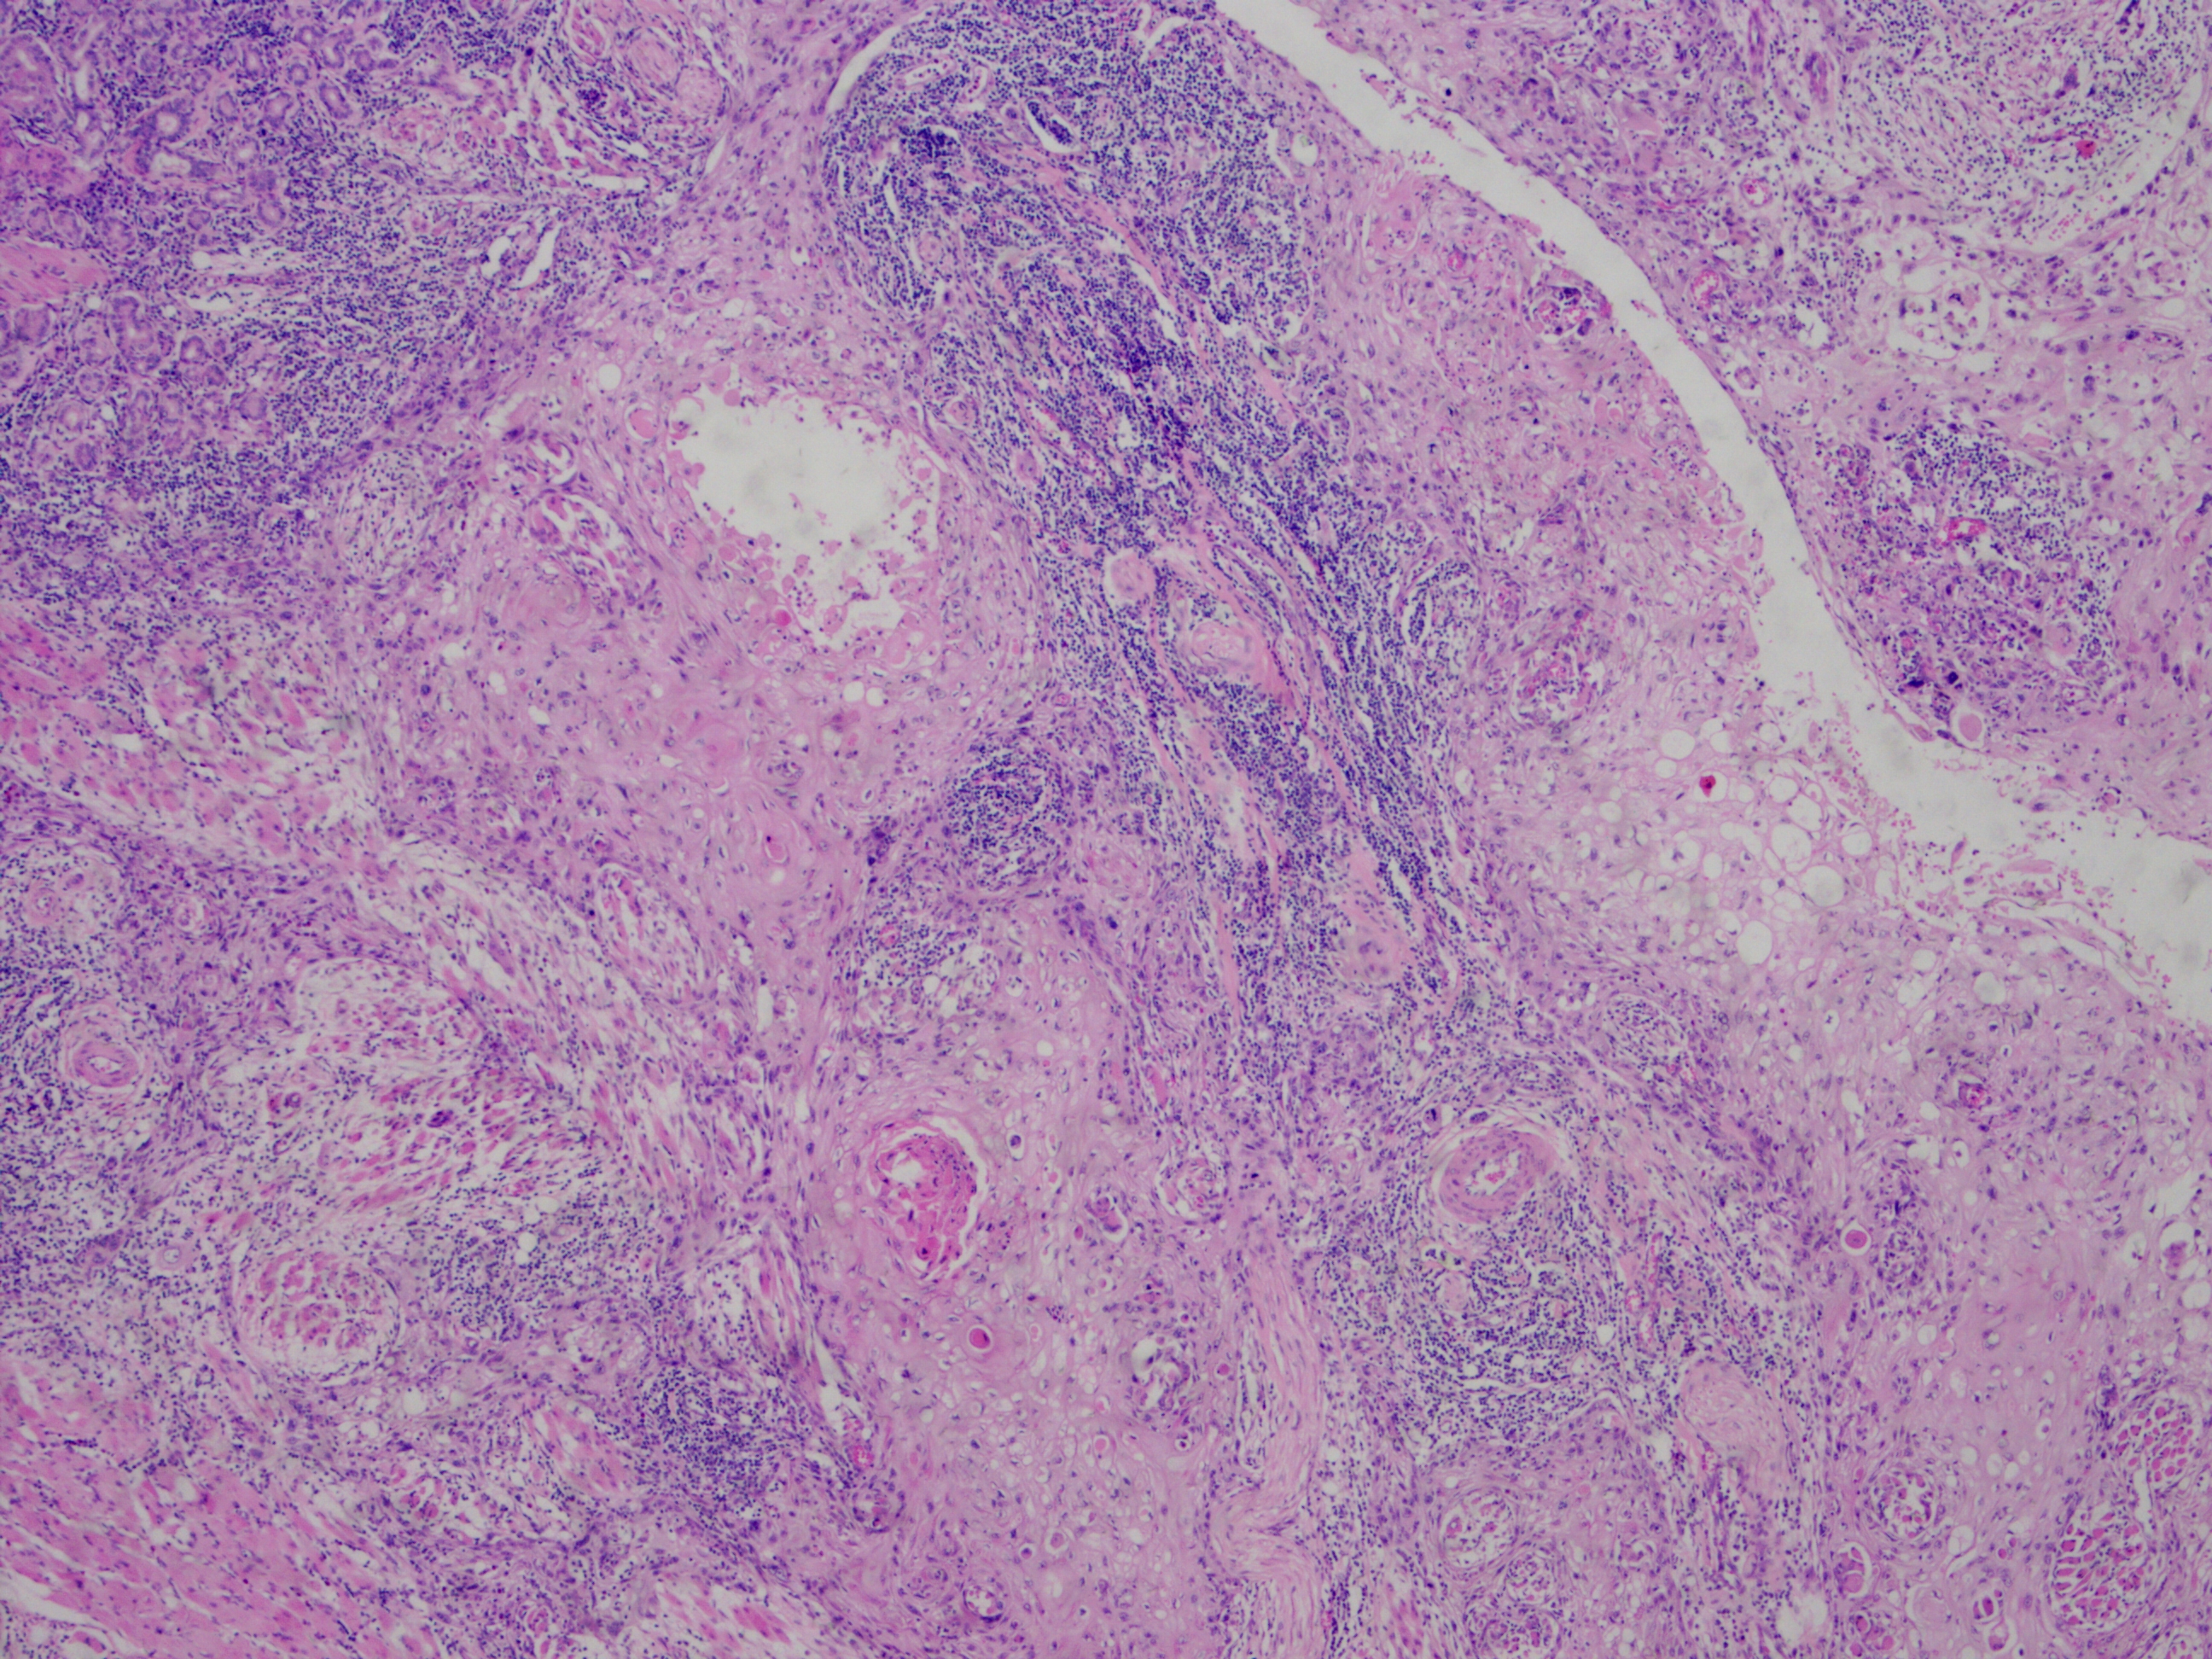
(H&E, original magnification ×40)
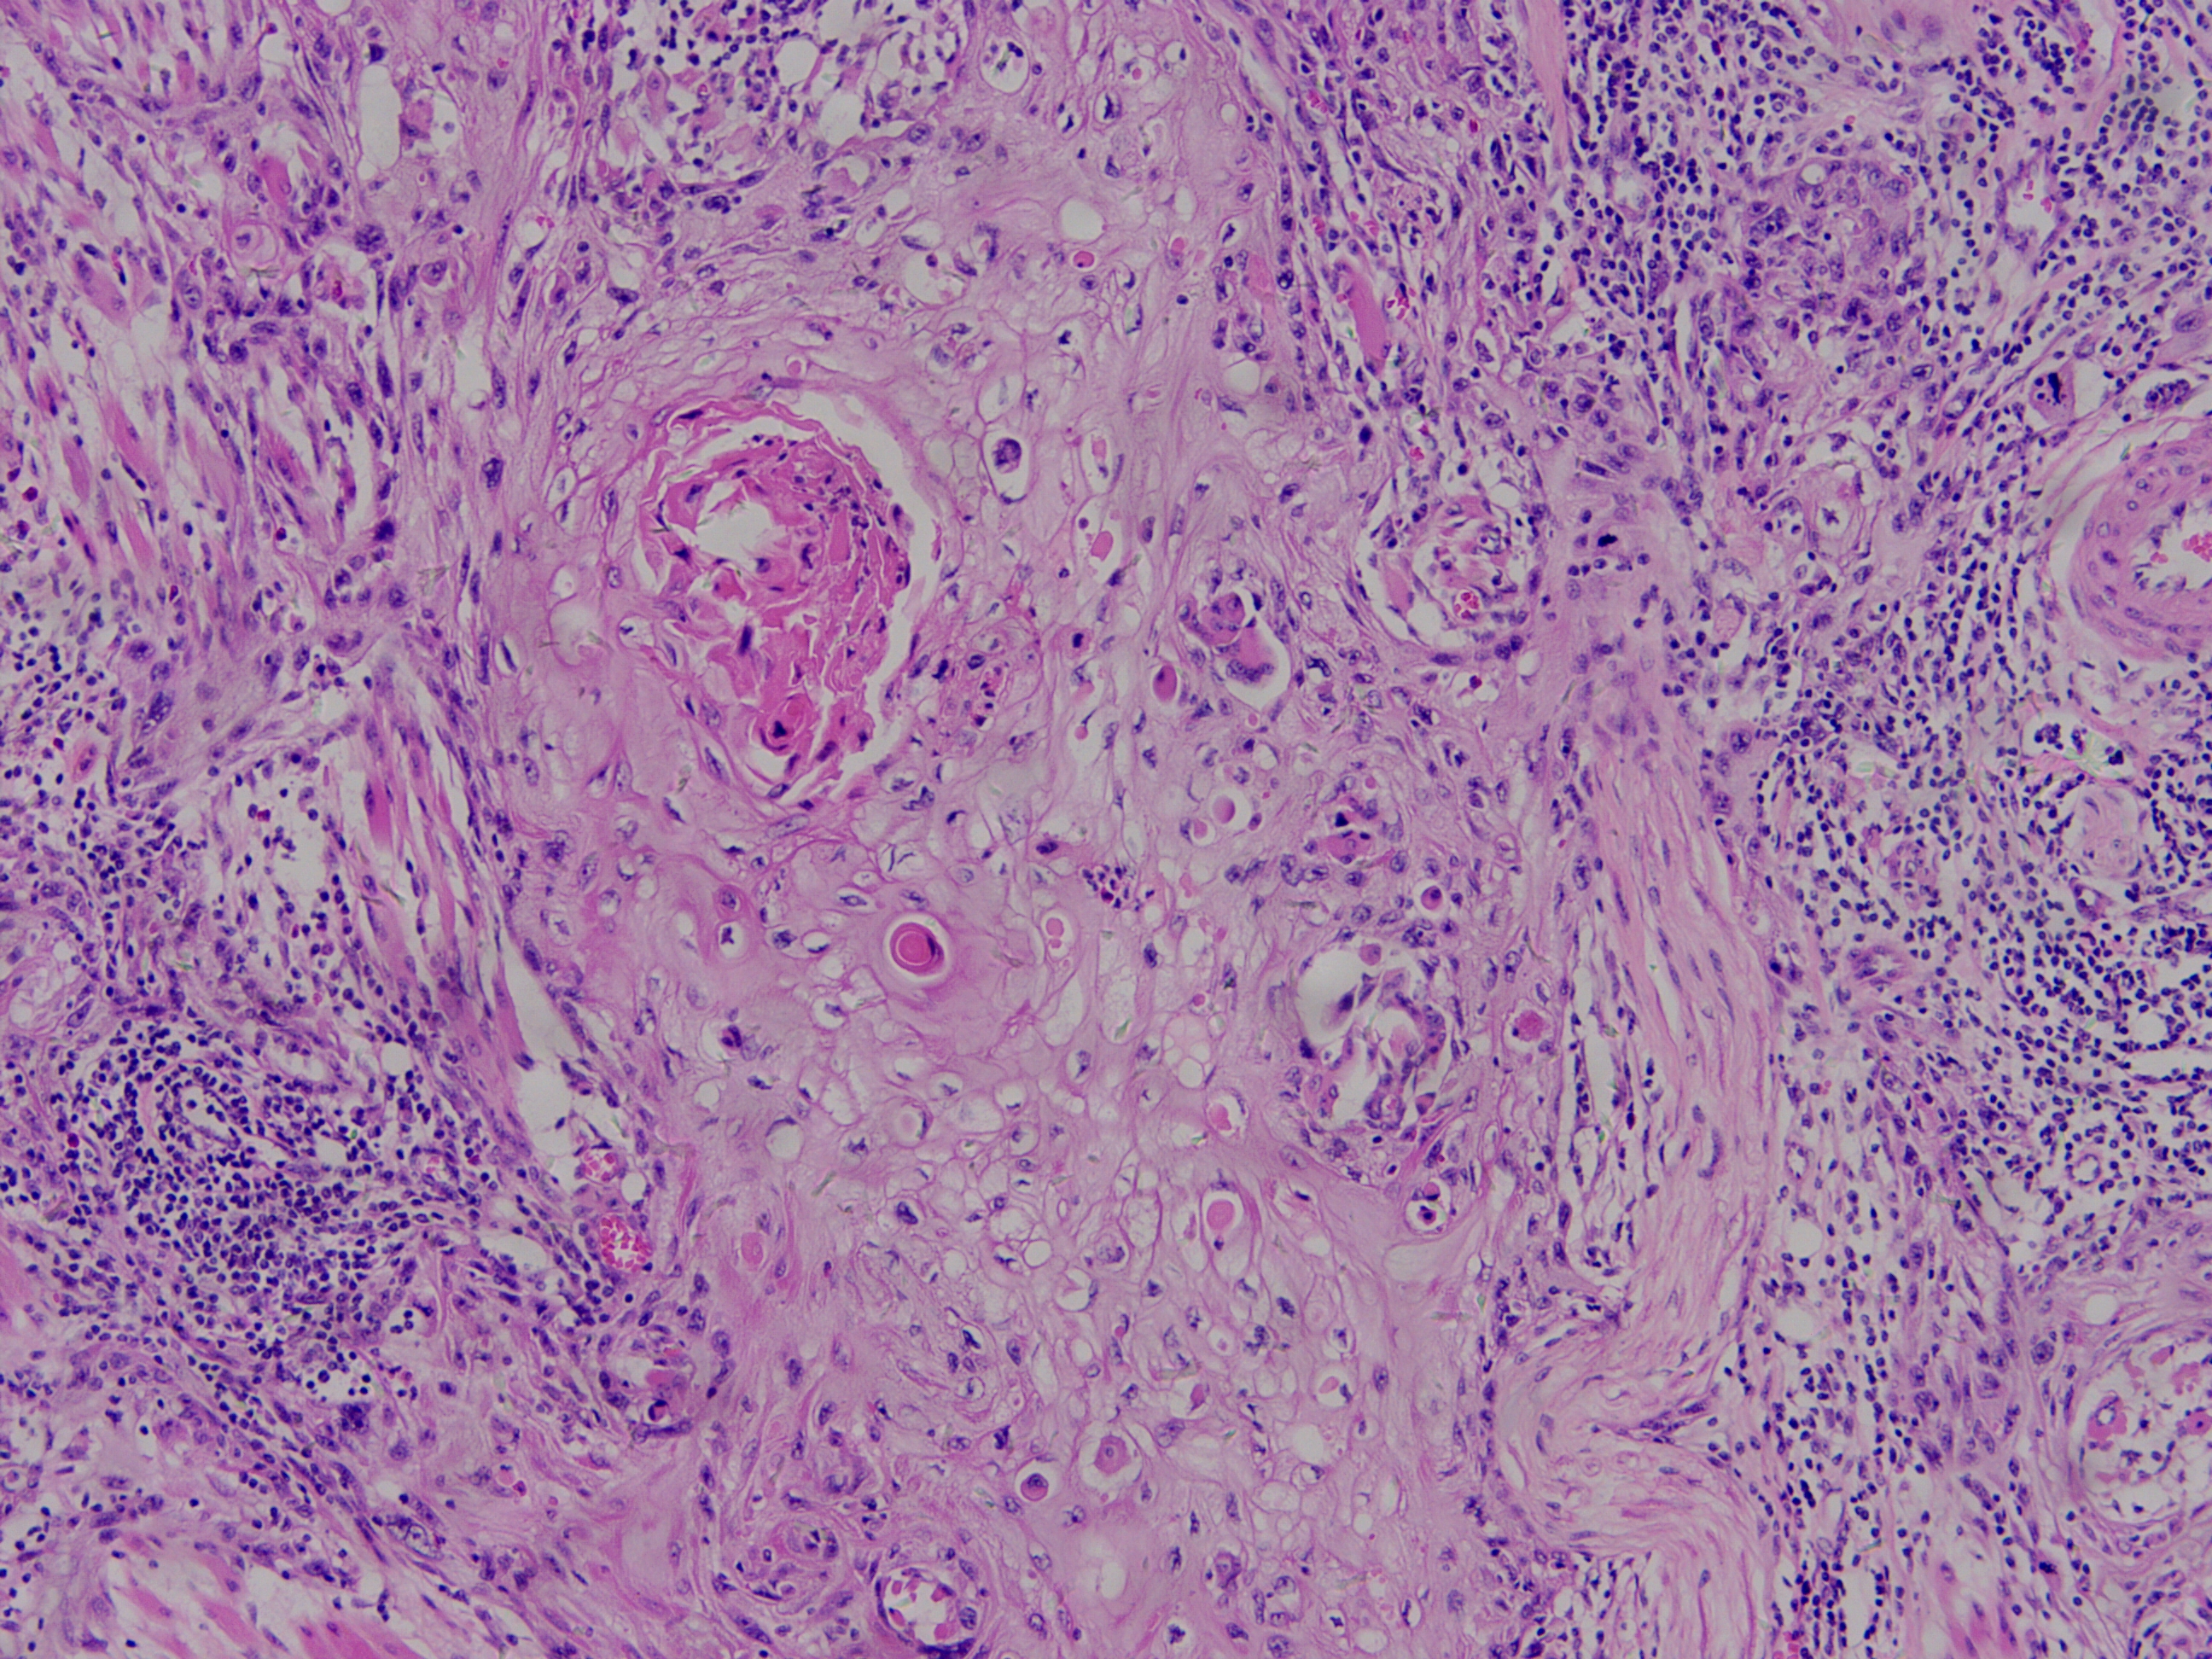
(H&E, original magnification ×100)
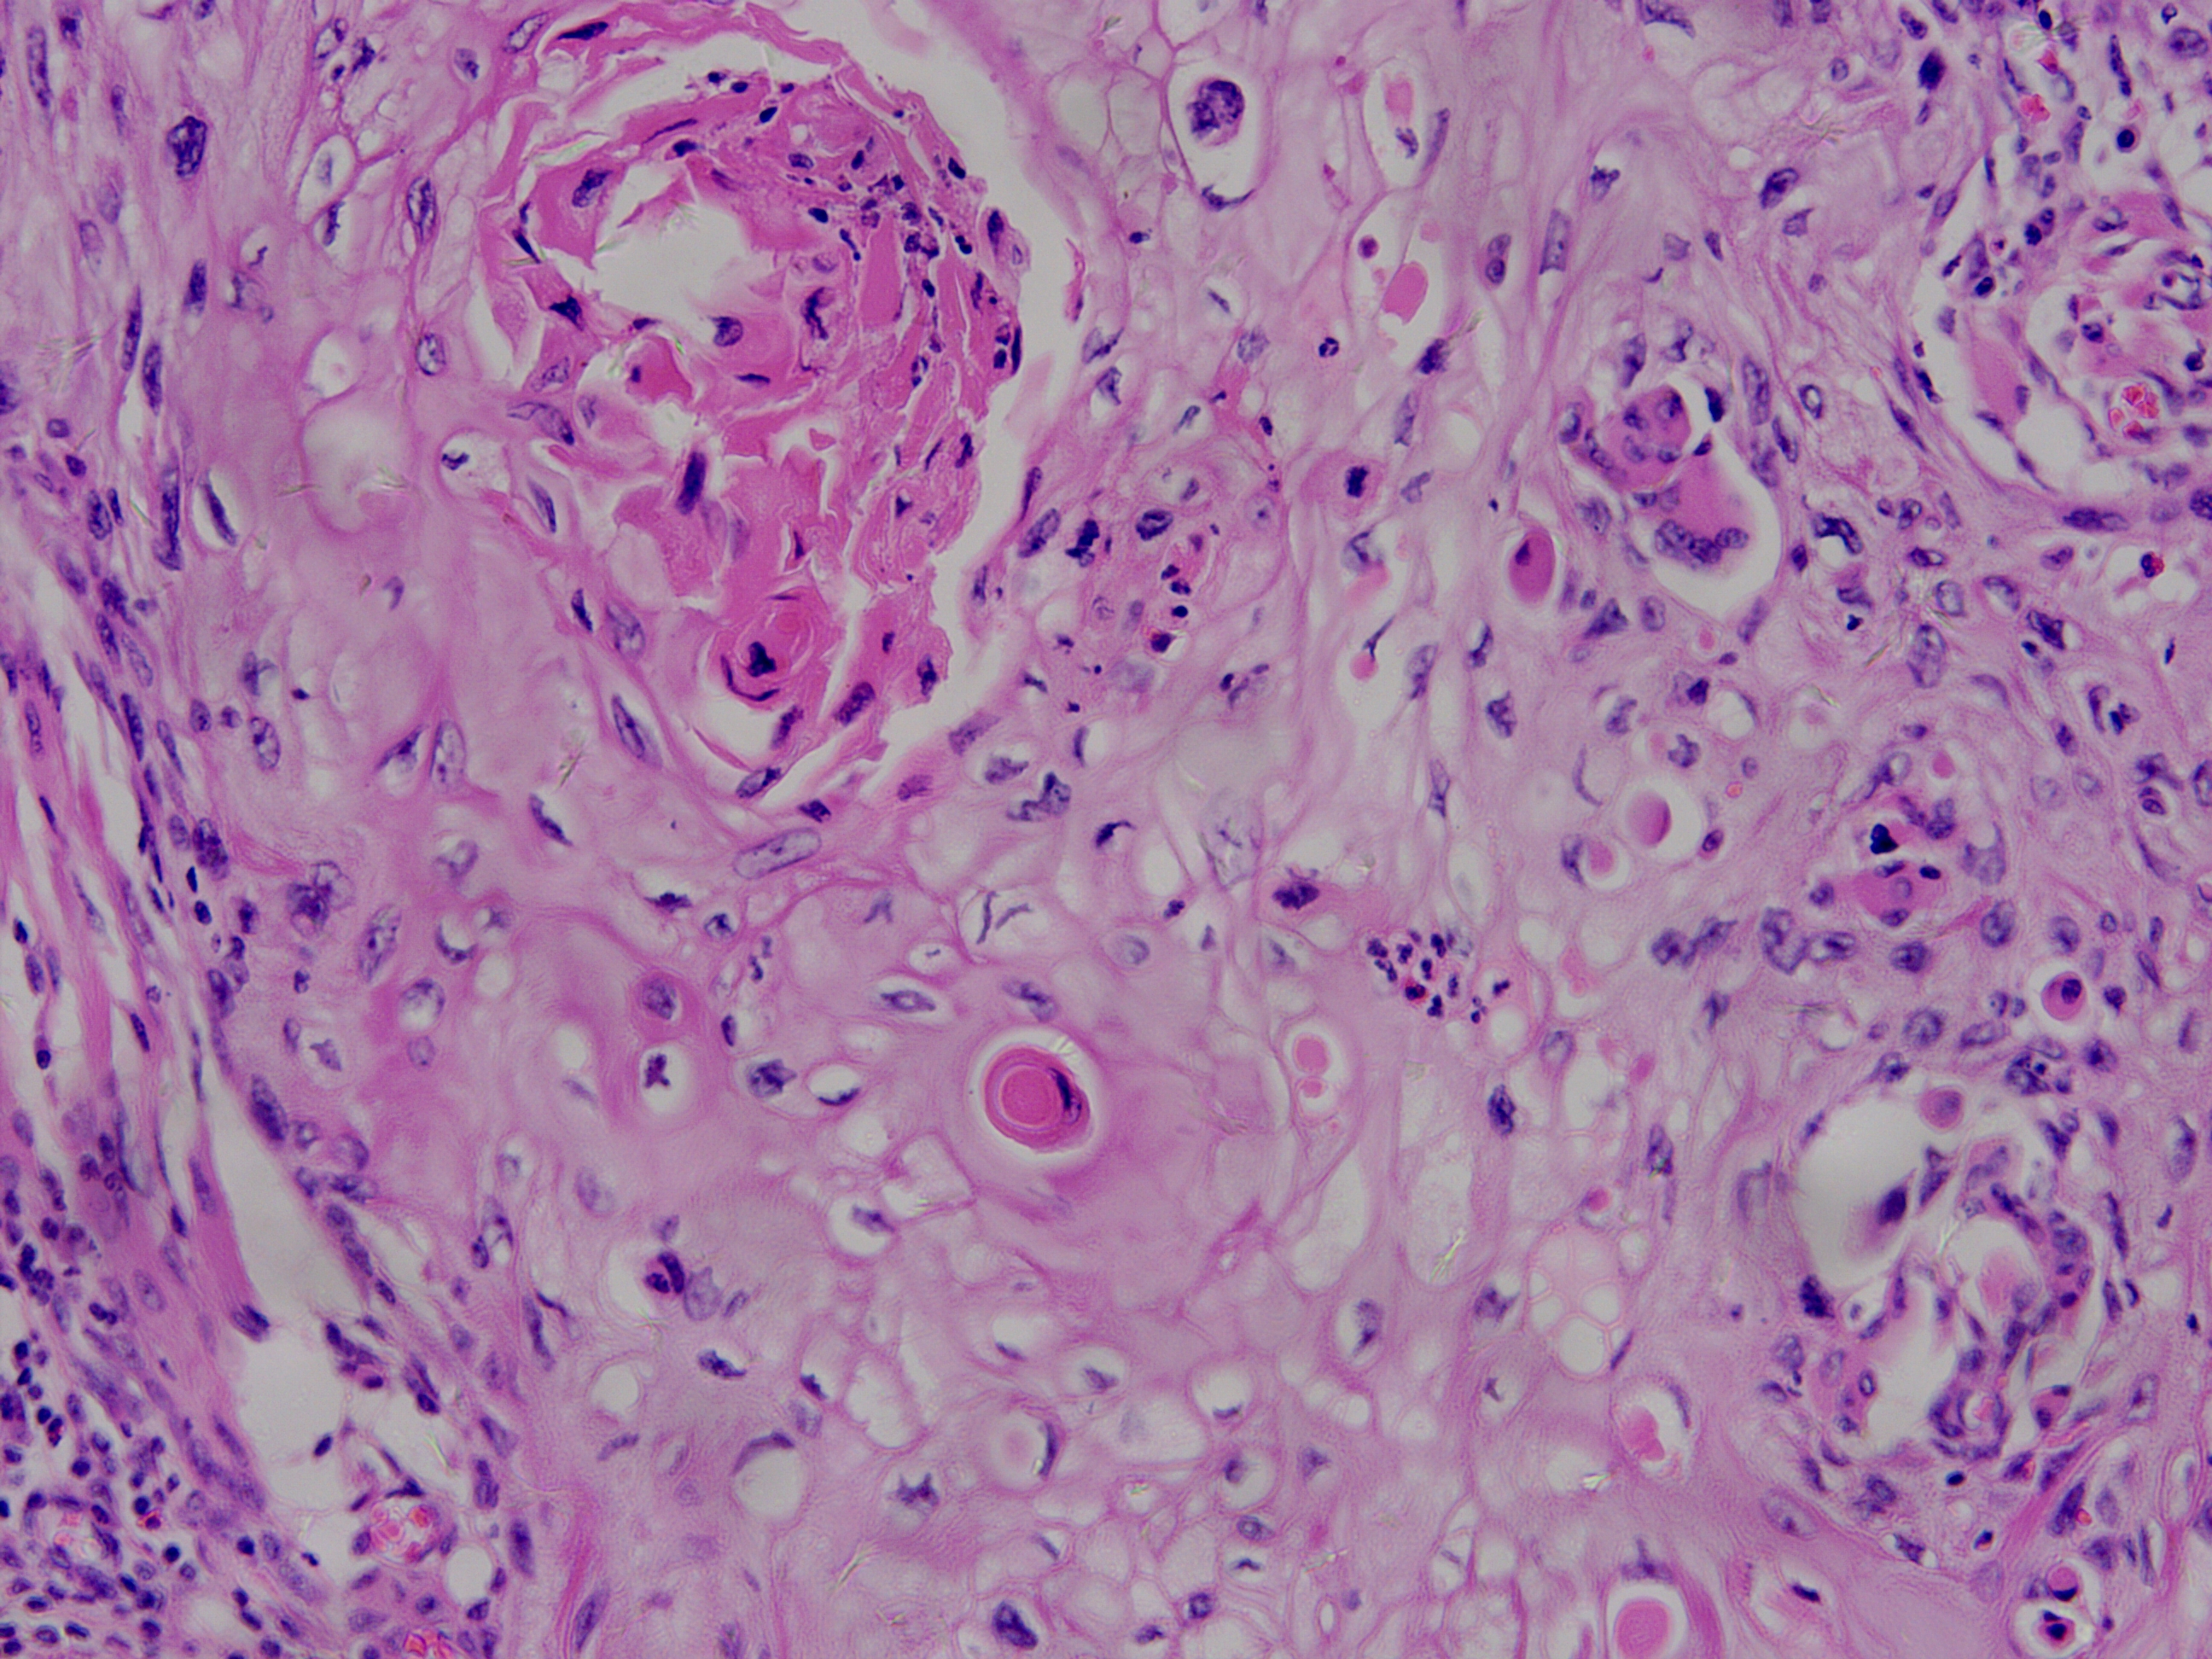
(H&E, original magnification ×200)
Three views of one area: a lesion removed from the tongue, stained with H&E, showing the tumor.
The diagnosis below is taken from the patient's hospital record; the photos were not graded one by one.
Diagnosis: oral squamous cell carcinoma
Histologic grade: well differentiated